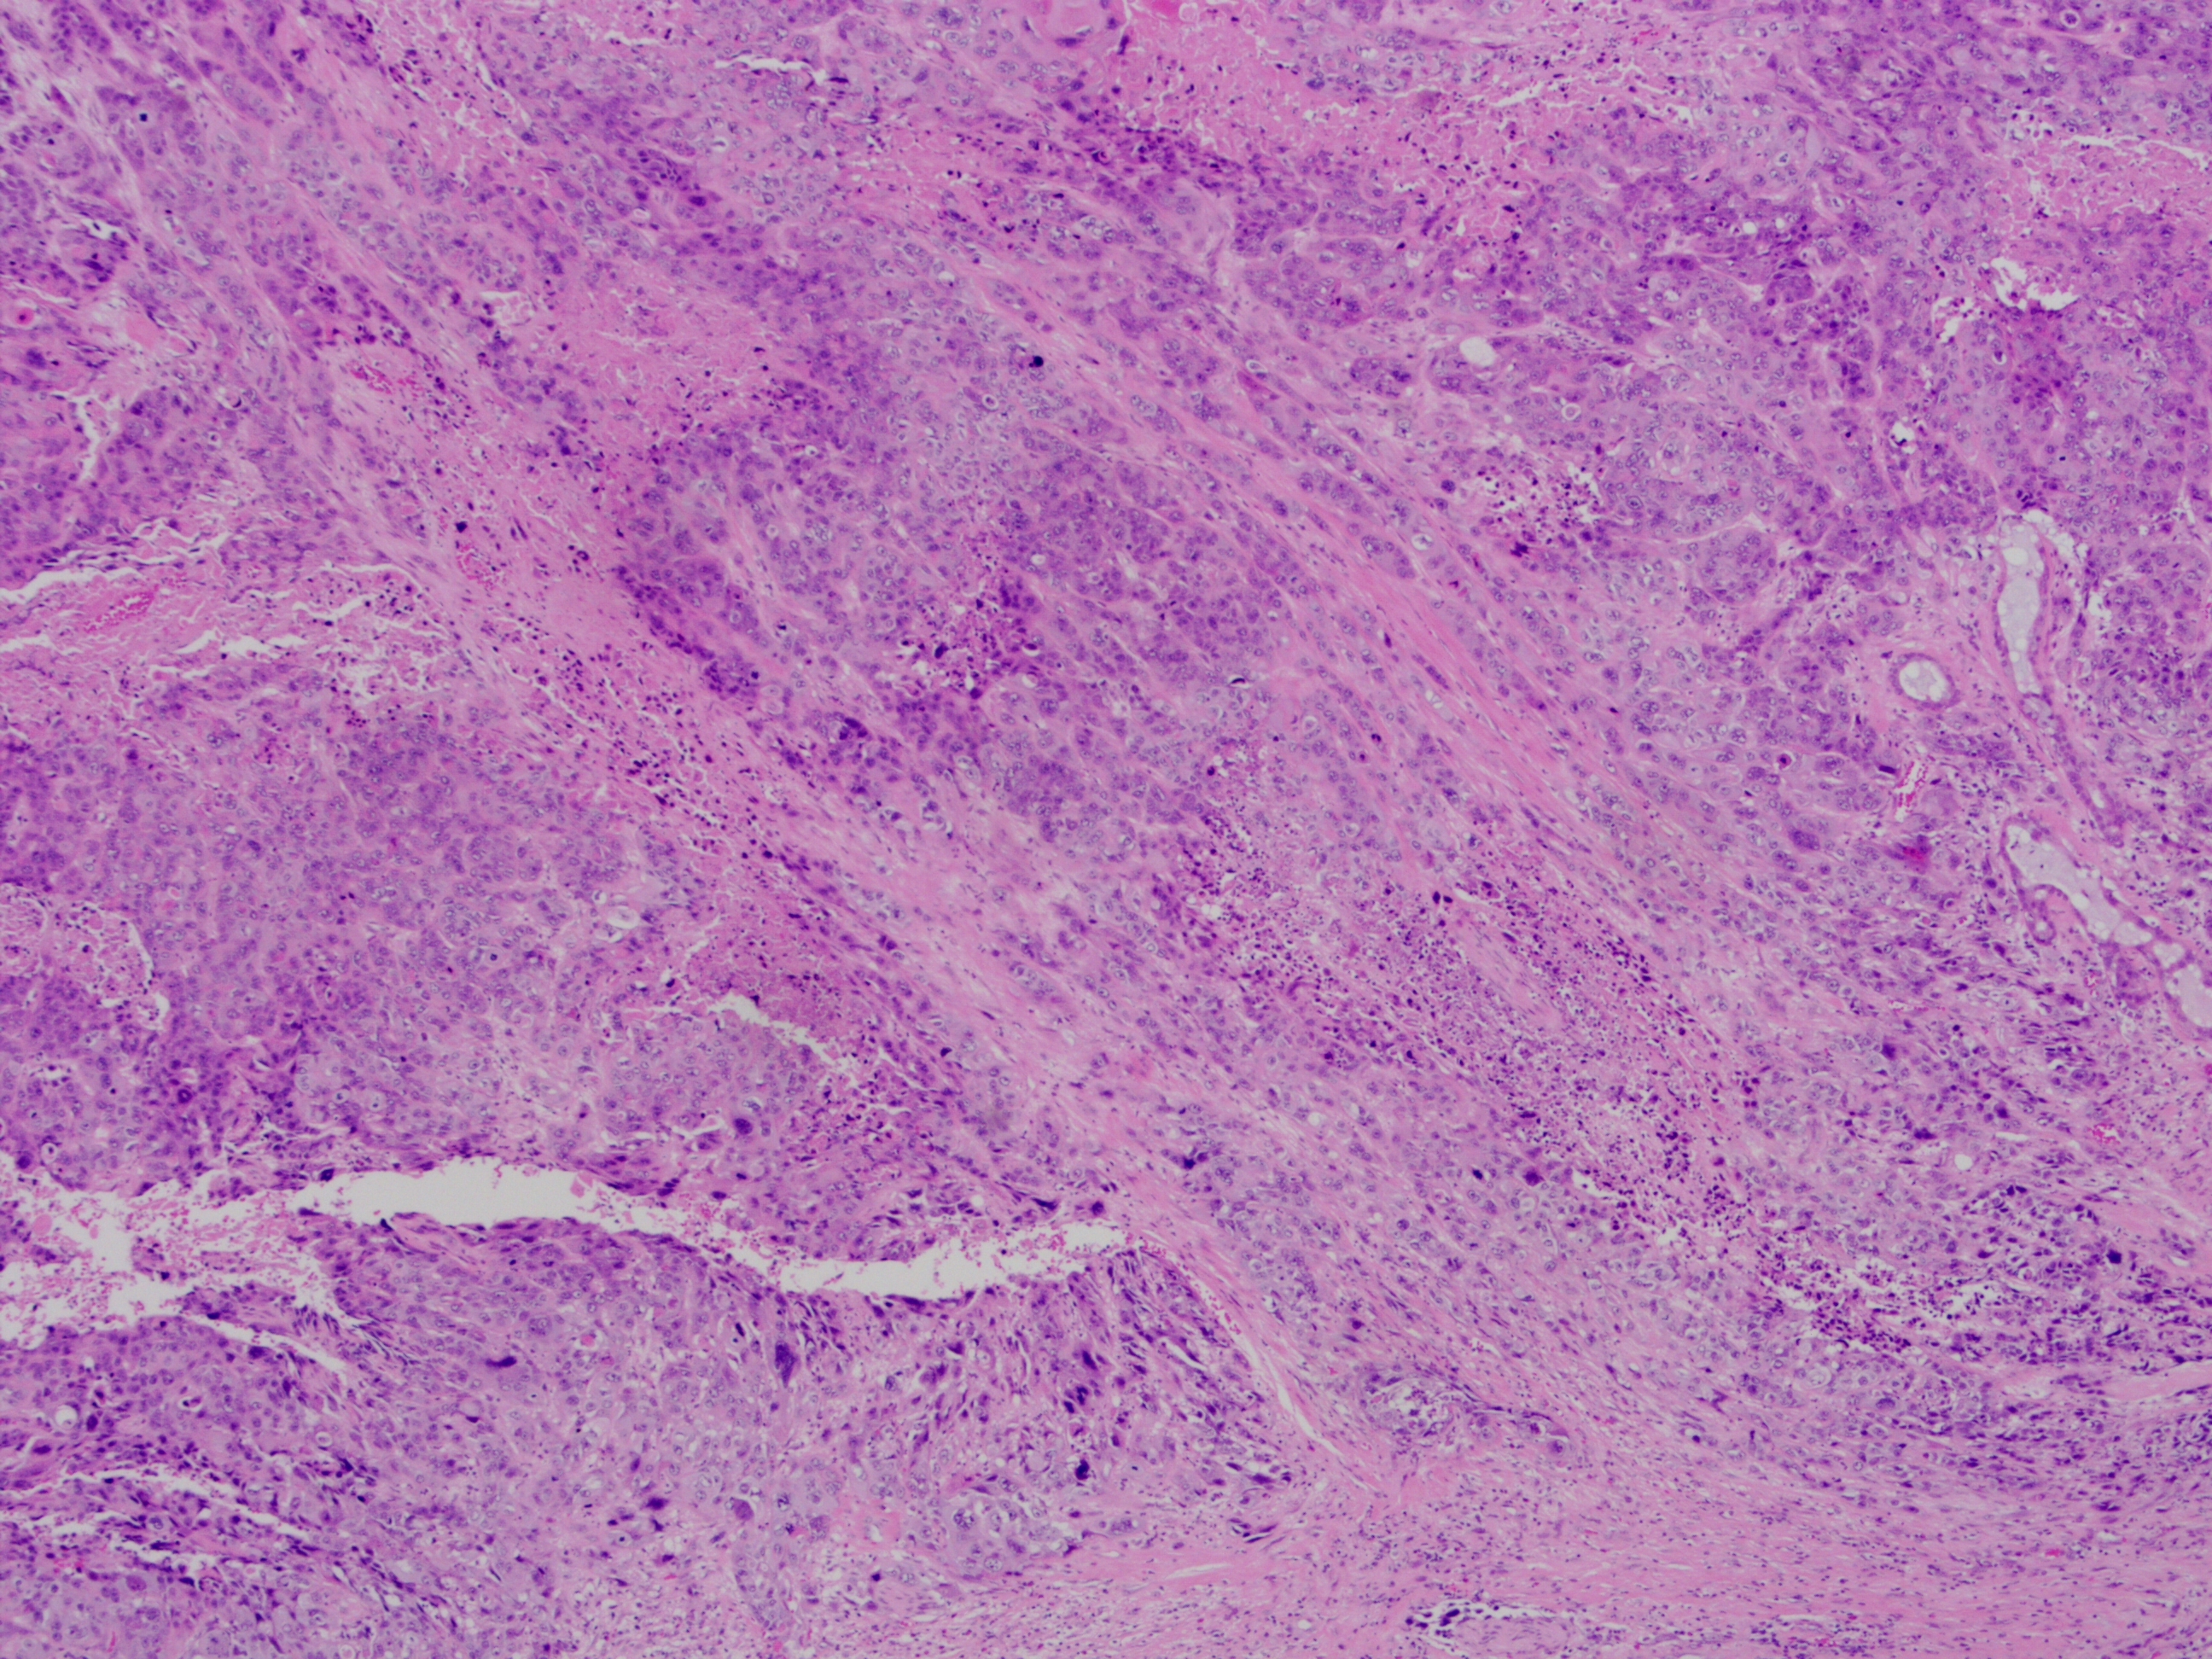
(H&E, 4× objective)
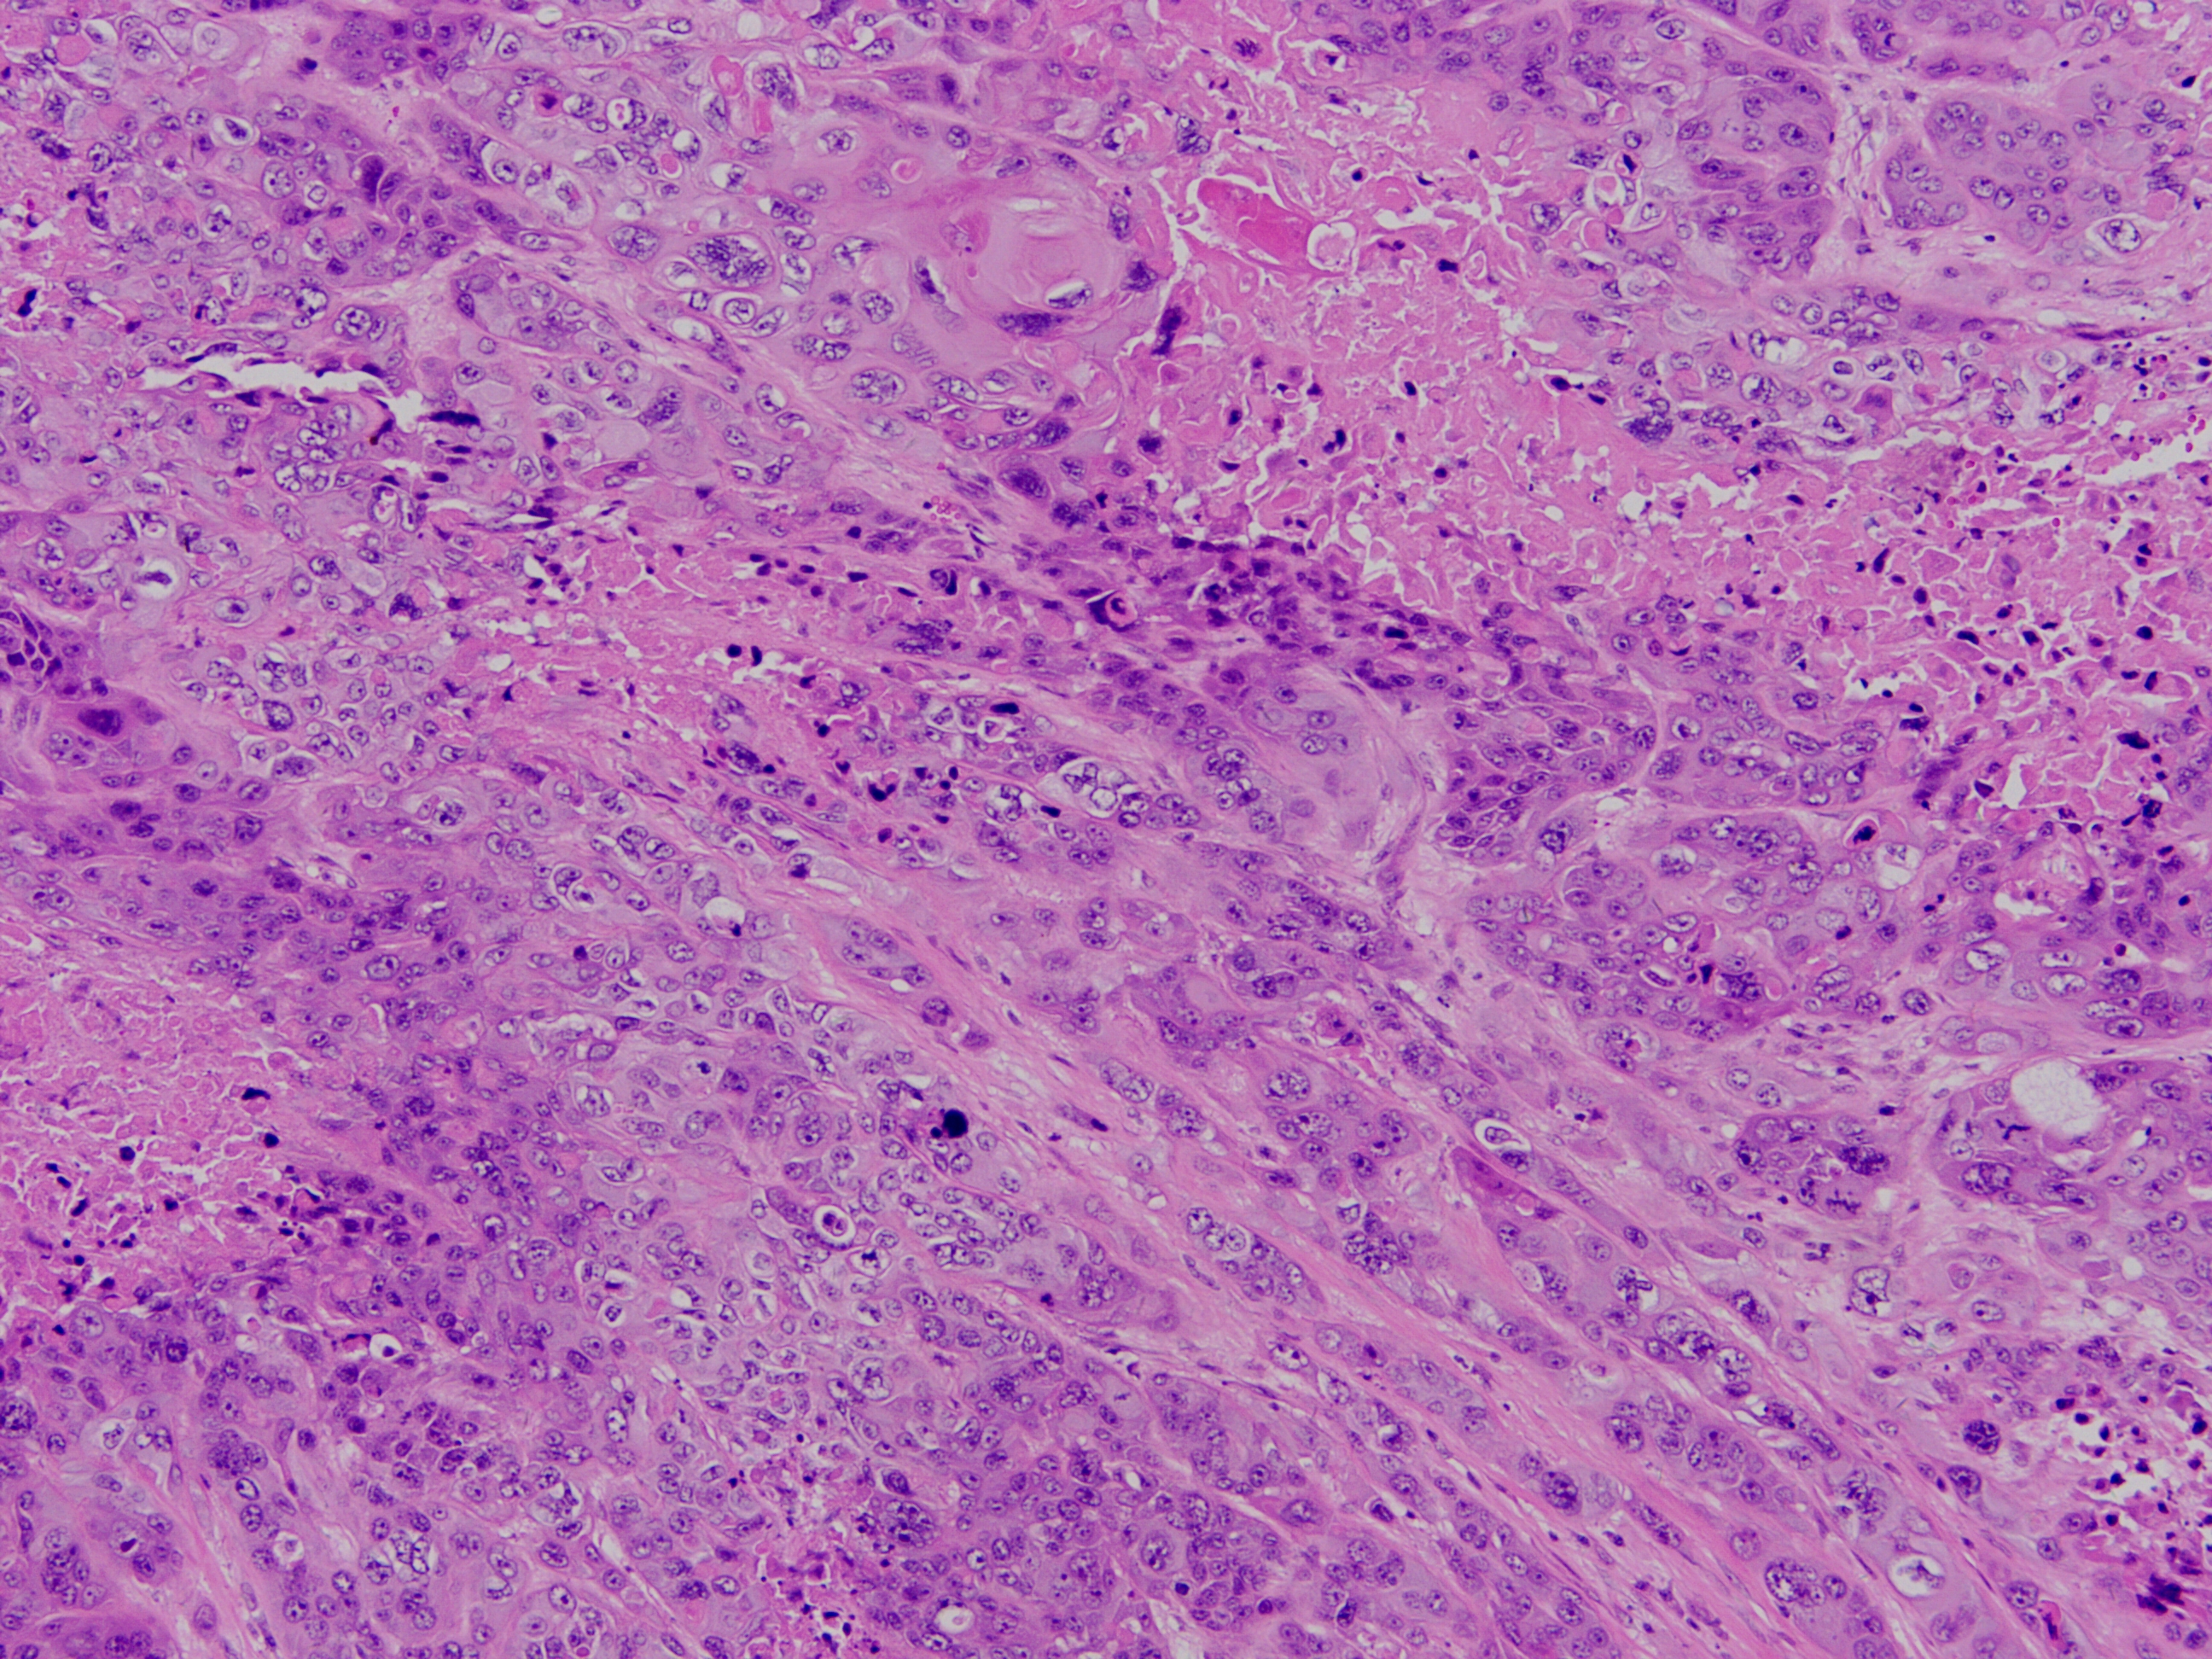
(H&E, 10× objective)
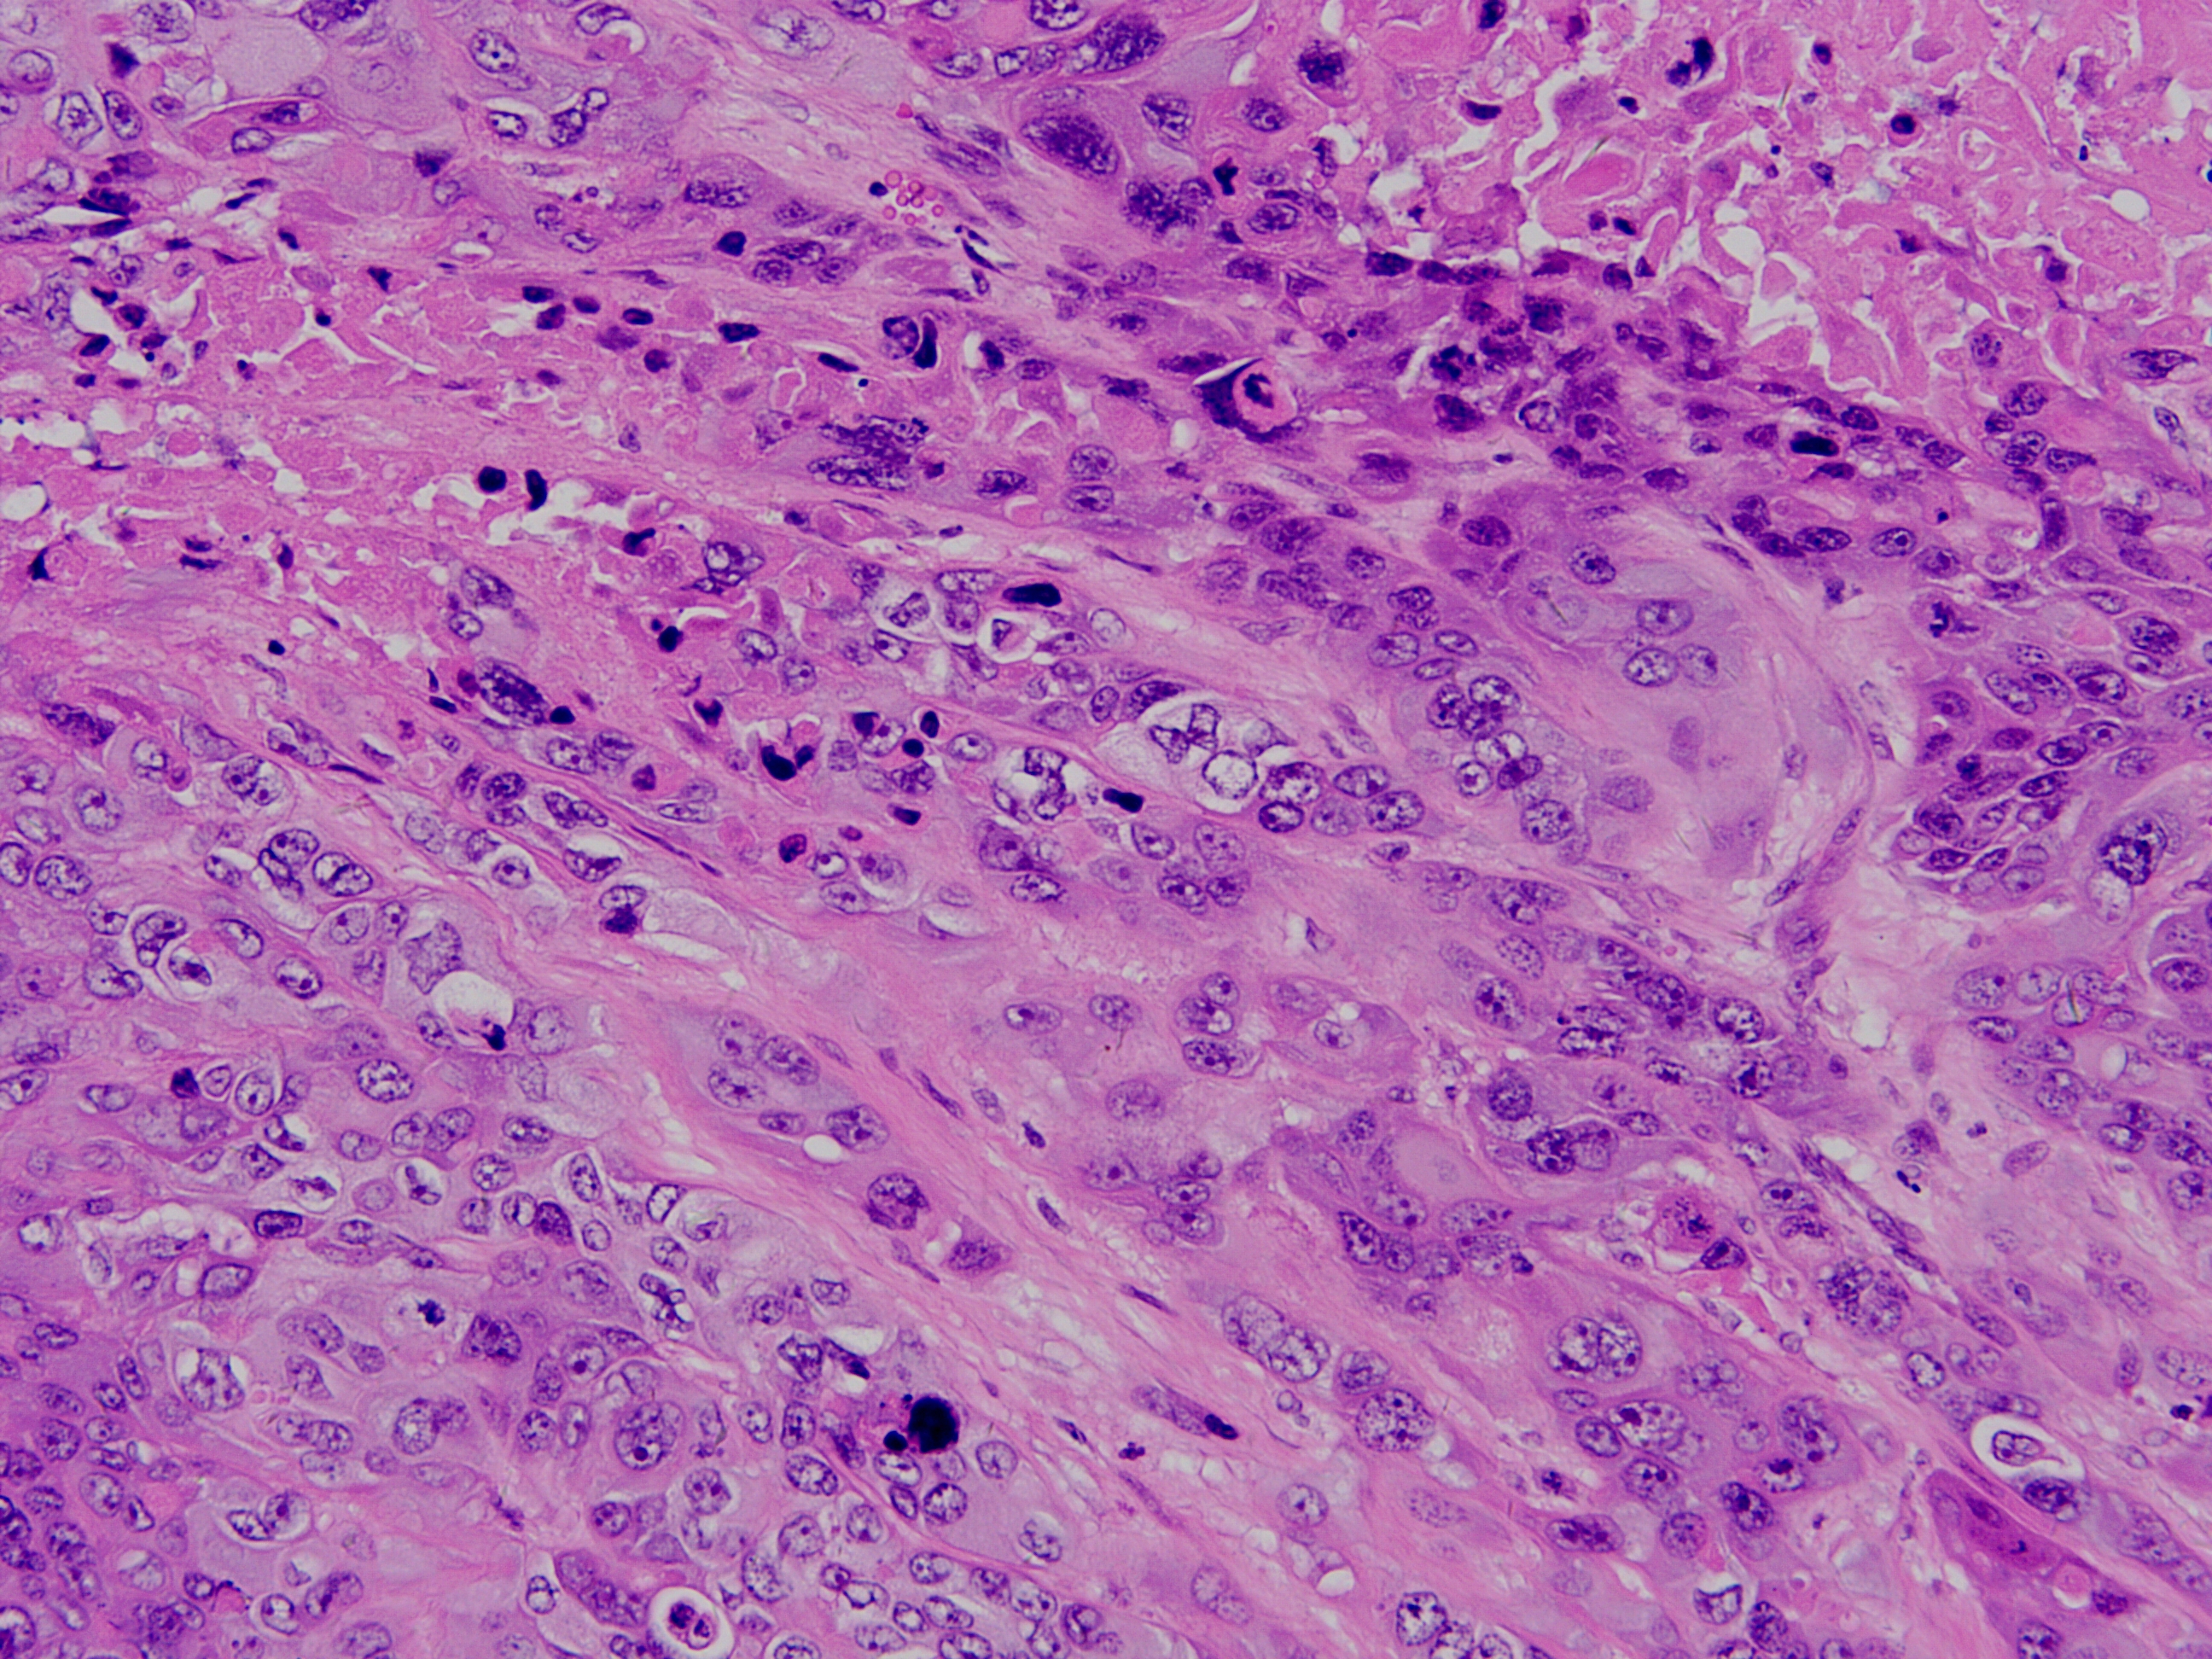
(H&E, 20× objective)
Histology of a lesion of the gingiva or jaw (H&E). The pathologist photographed the center of the lesion.
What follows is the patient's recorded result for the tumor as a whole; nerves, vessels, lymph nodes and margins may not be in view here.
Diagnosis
Poorly differentiated squamous cell carcinoma (G3).
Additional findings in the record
Recorded findings include perineural invasion. There is no record of intravascular tumor emboli or lymph node metastasis. The record gives the surgical margin as negative.